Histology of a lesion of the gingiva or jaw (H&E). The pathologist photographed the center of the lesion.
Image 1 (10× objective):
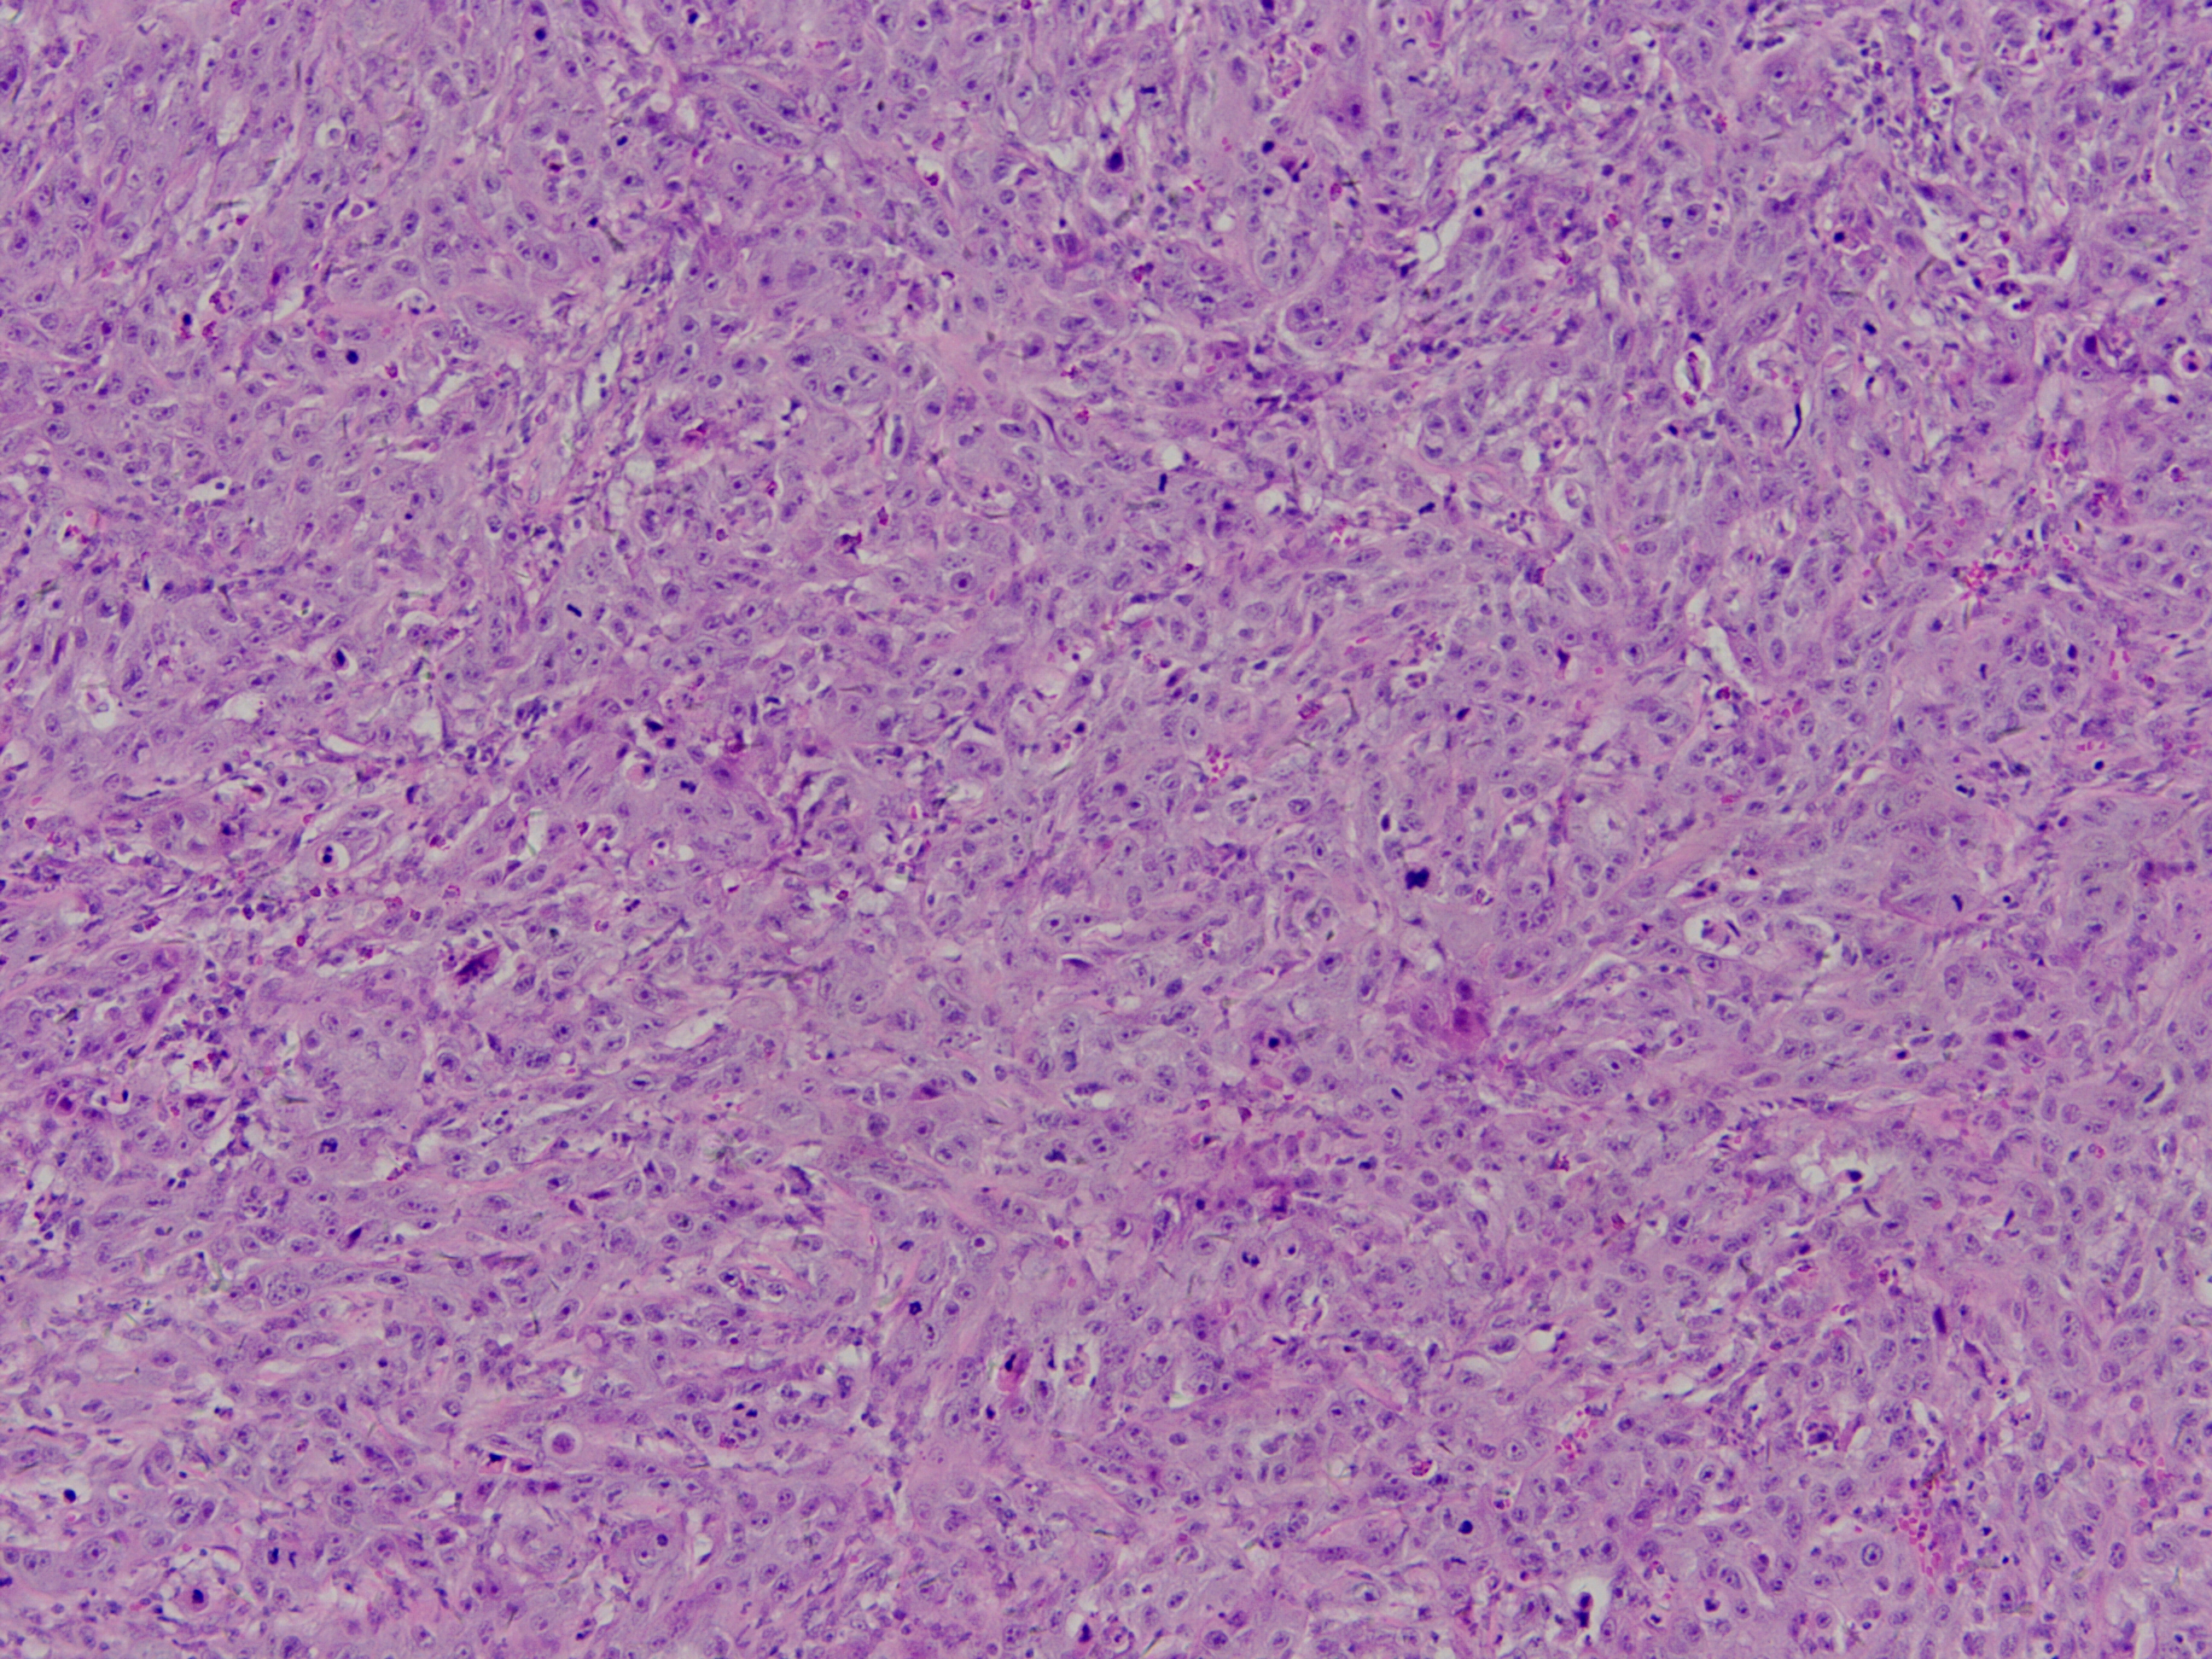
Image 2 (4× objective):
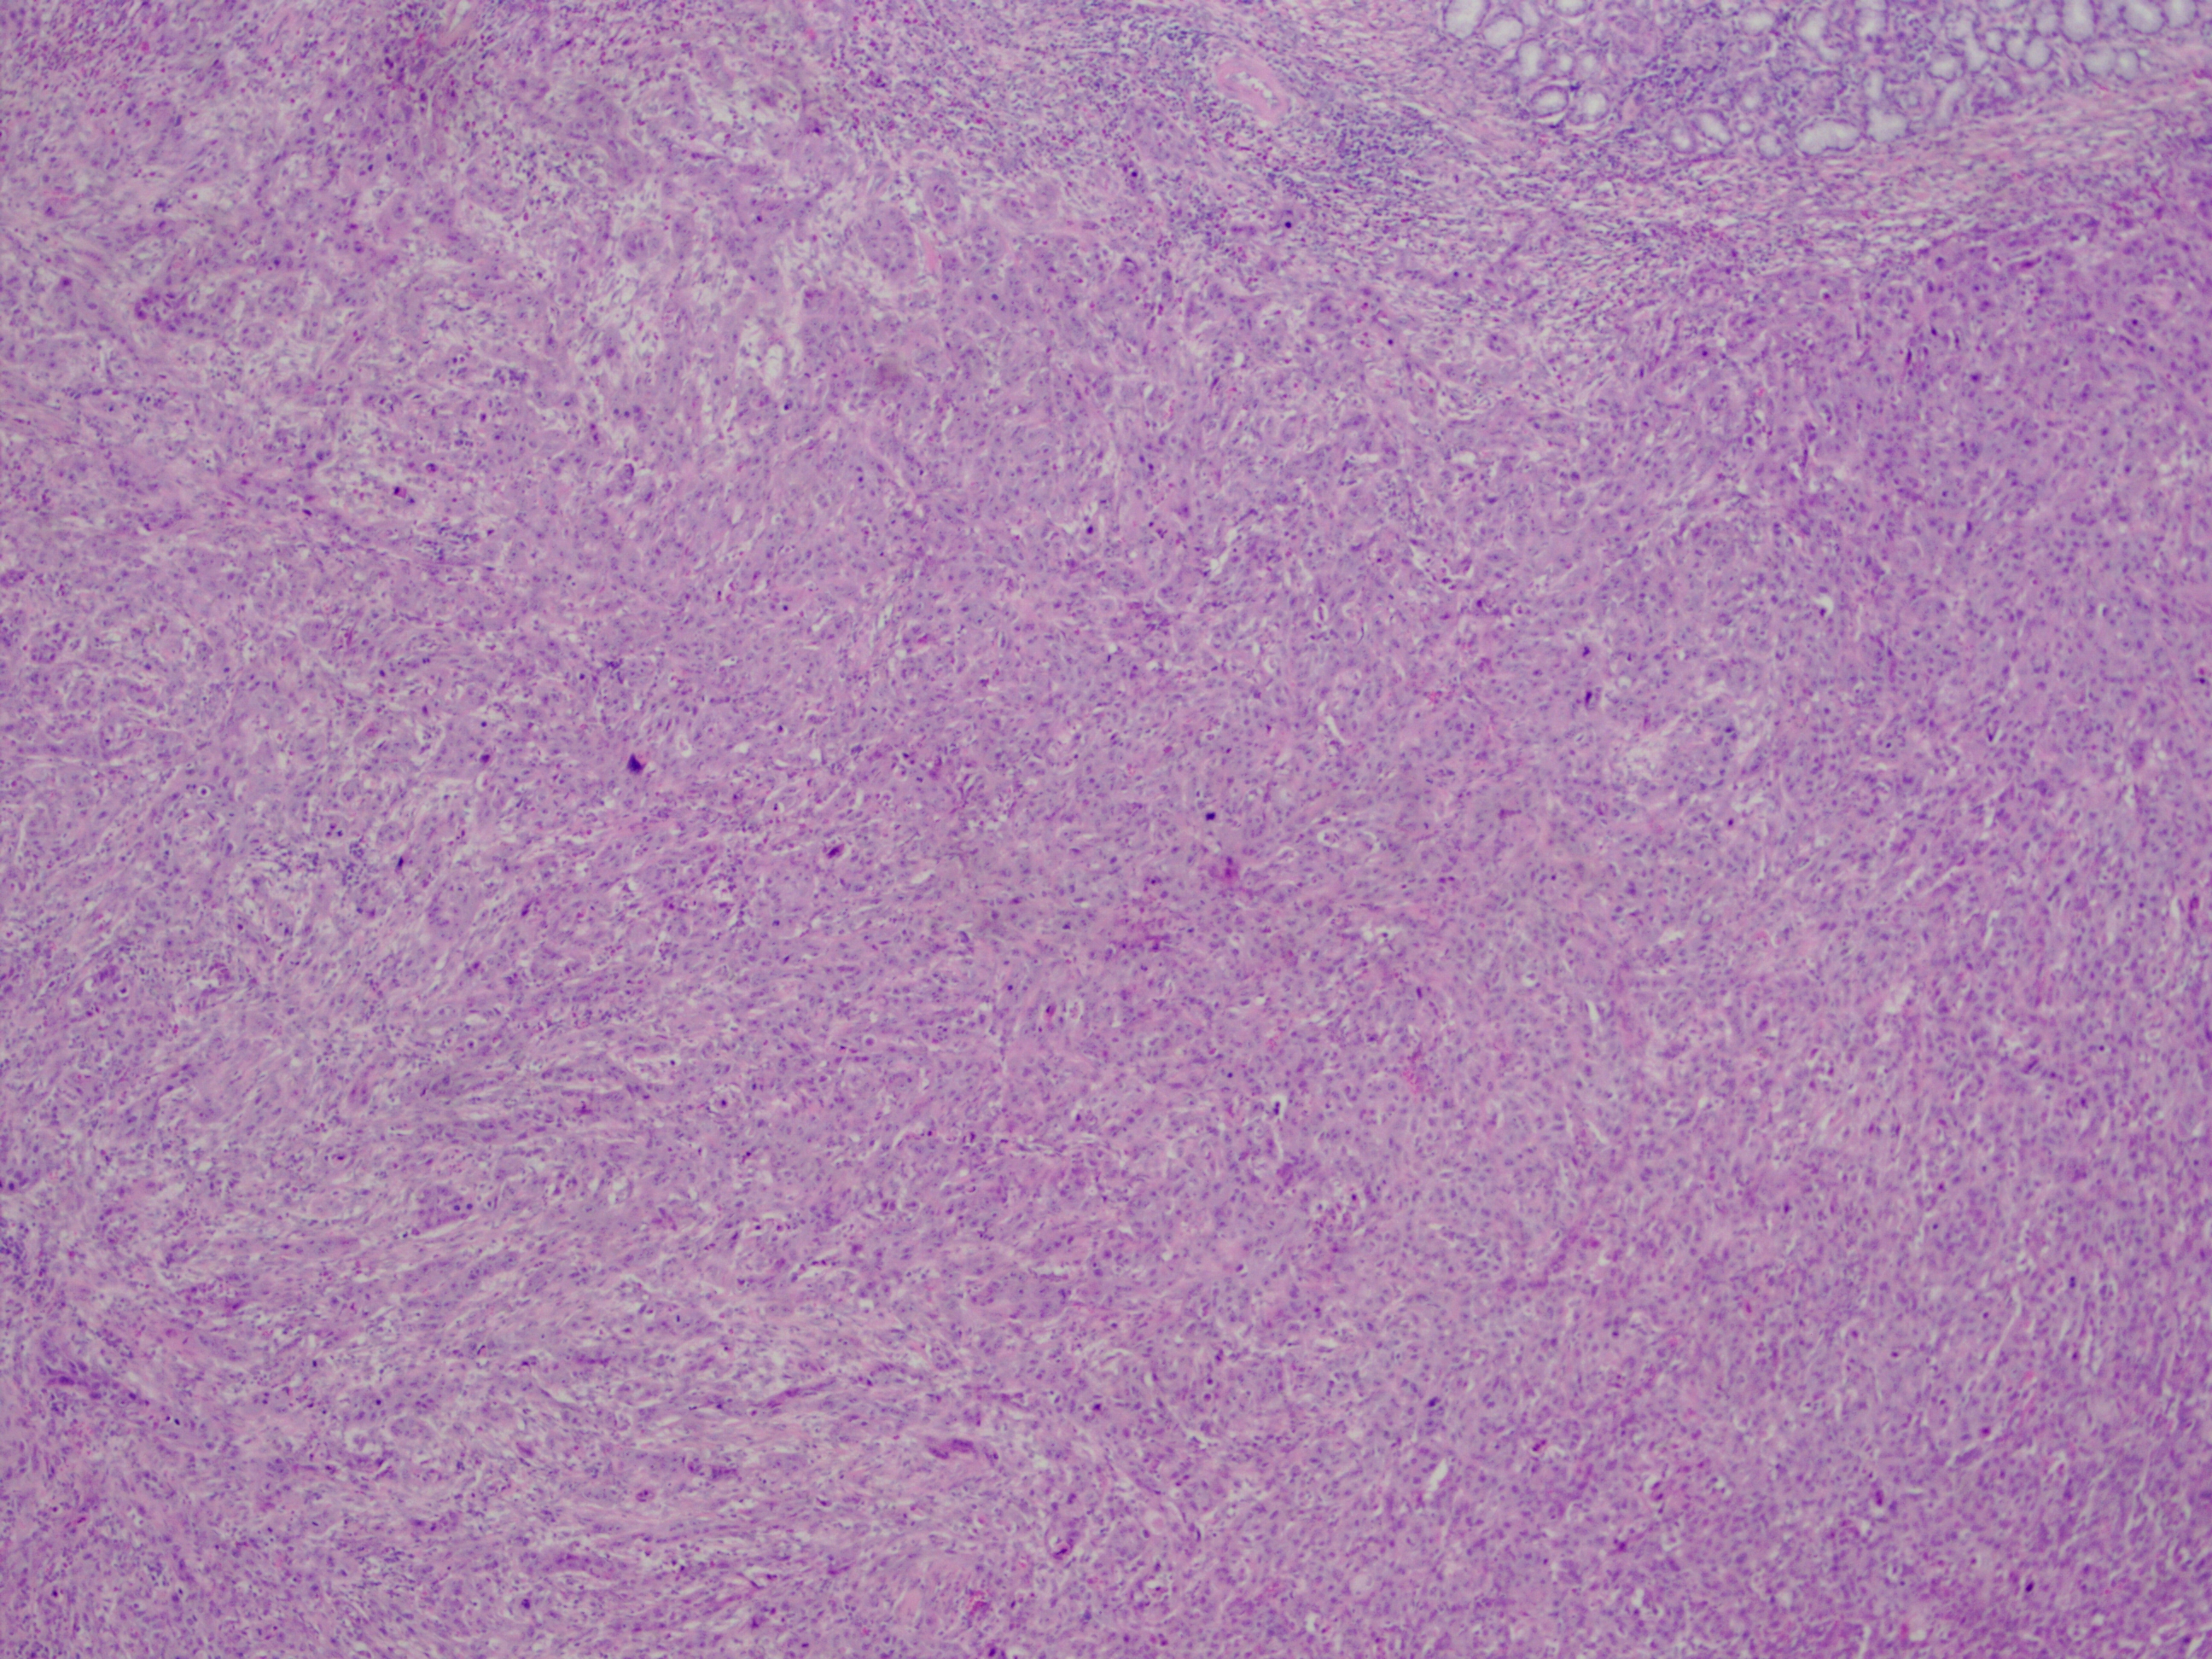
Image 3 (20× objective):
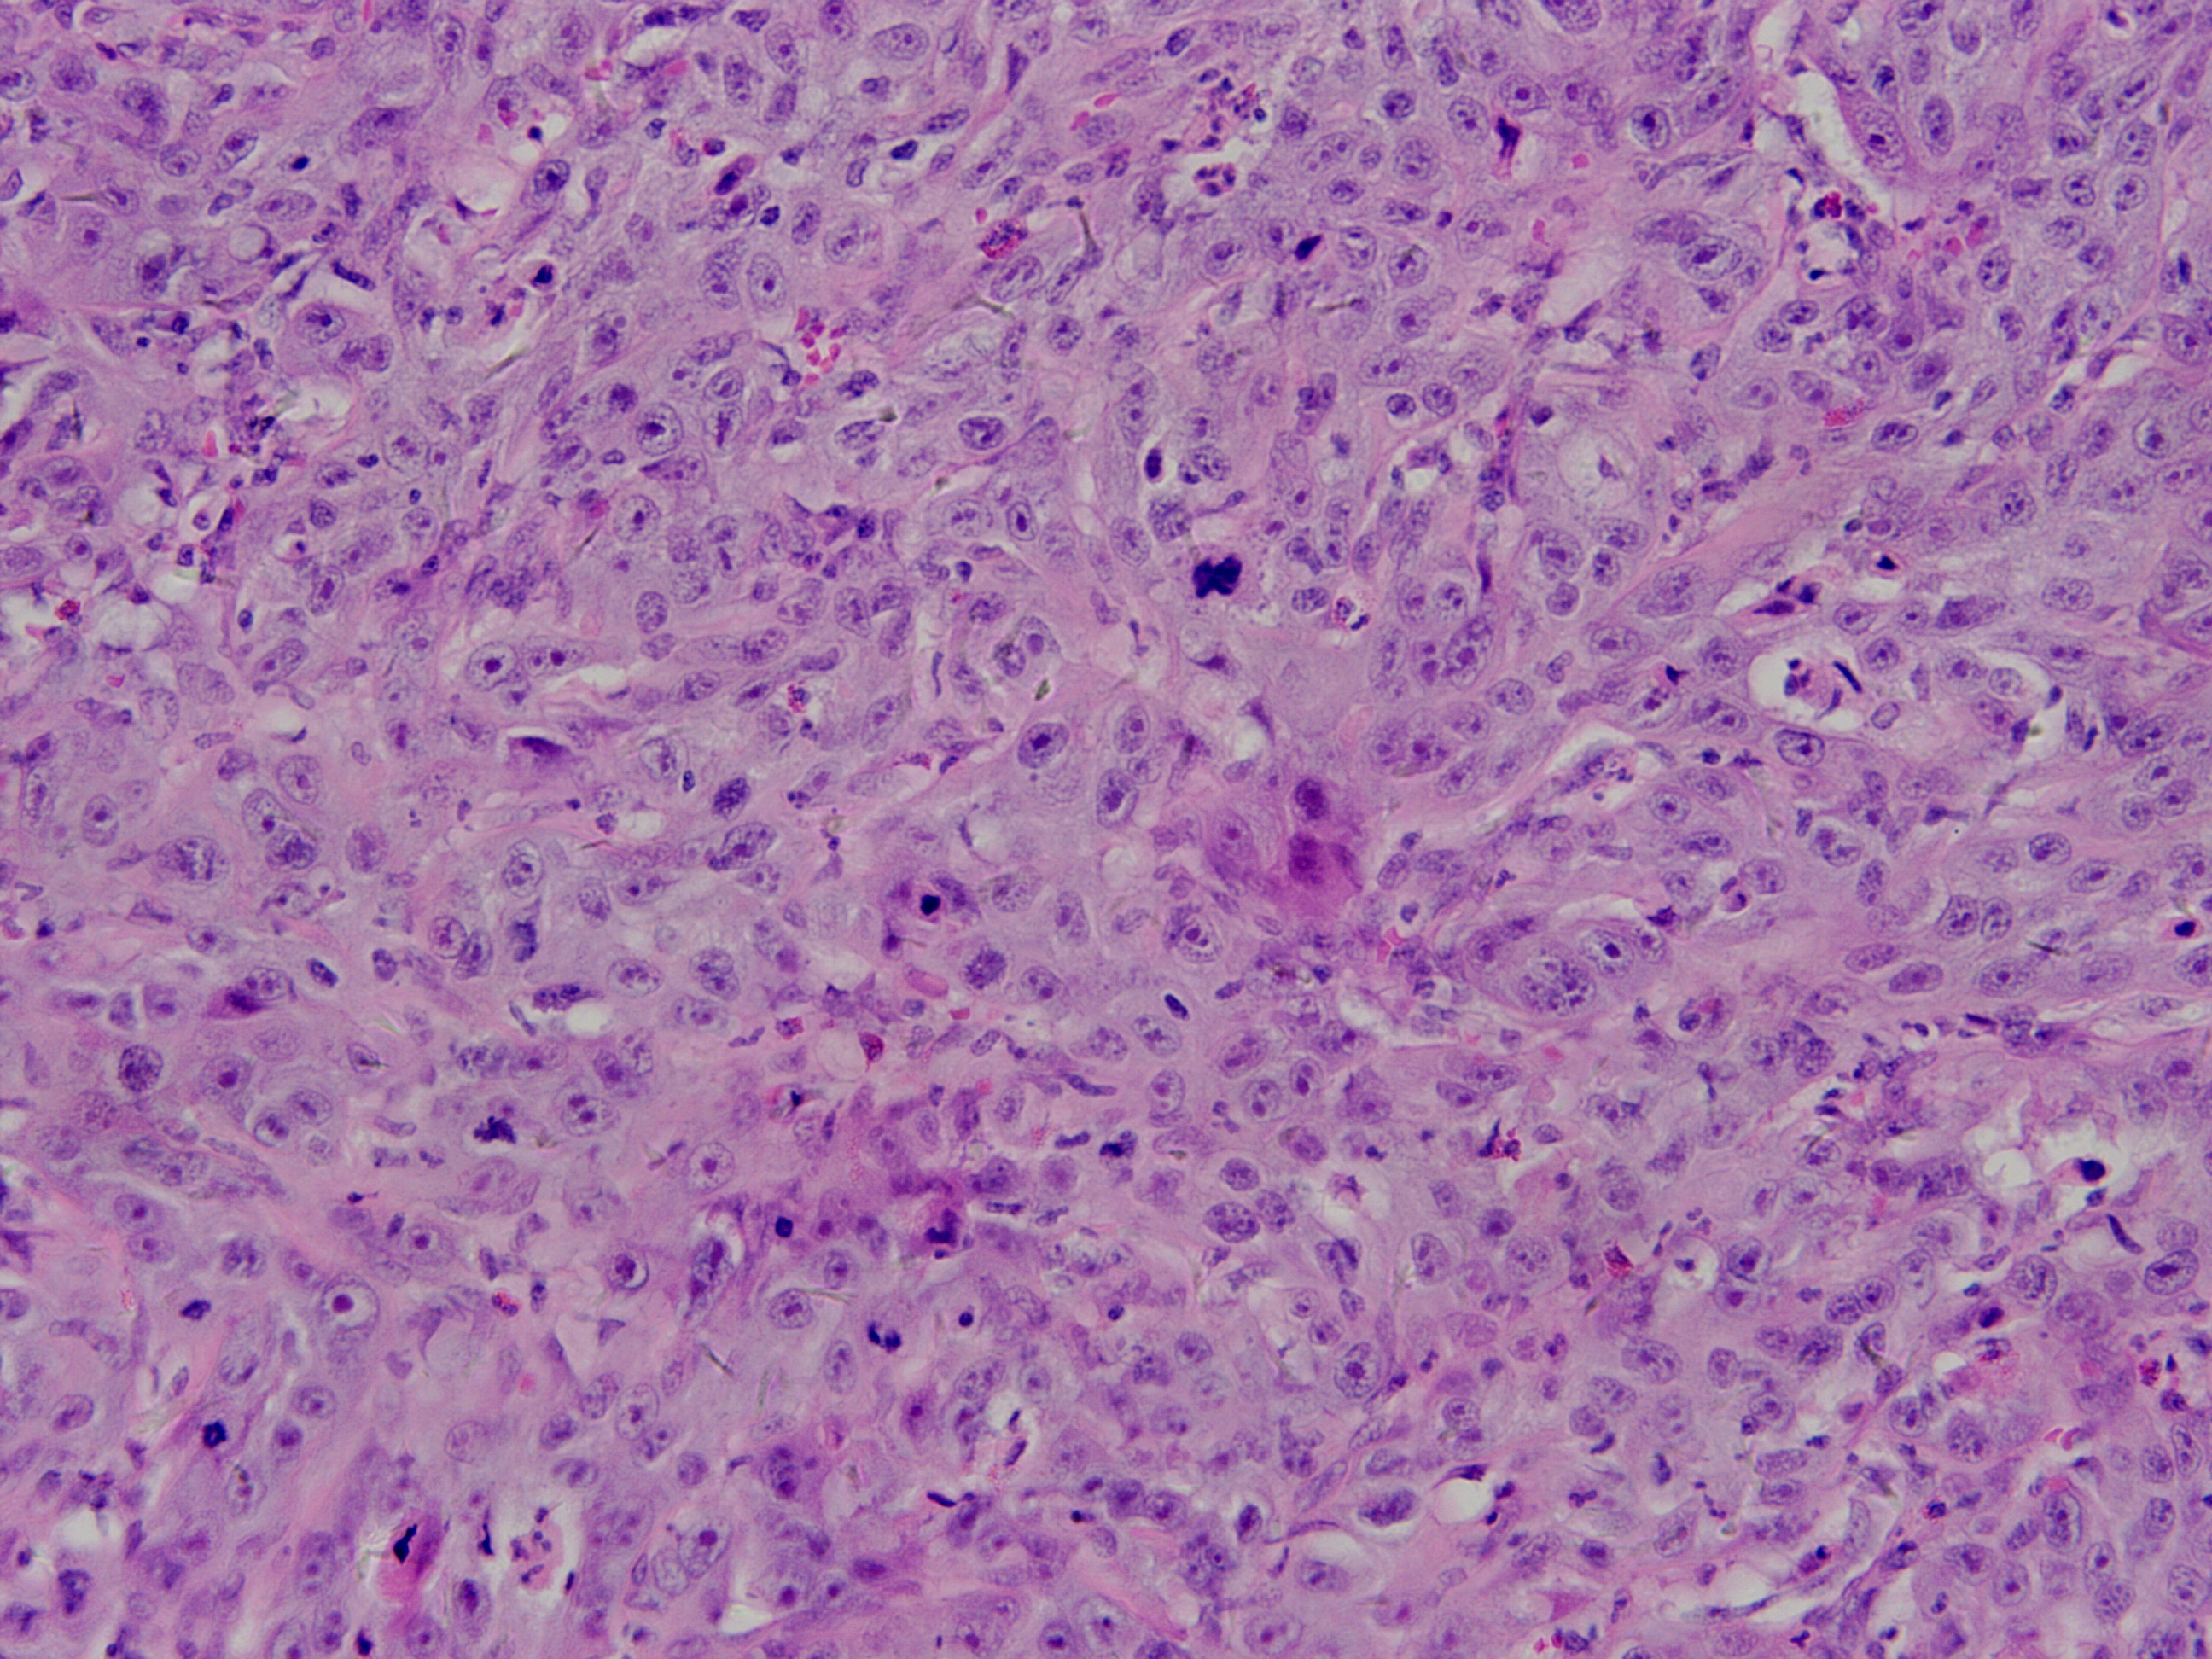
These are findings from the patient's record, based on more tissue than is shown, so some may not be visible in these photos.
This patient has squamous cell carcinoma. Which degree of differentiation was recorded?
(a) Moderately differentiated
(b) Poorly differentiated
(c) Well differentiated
Poorly differentiated (option b).
The record shows no intravascular tumor emboli, perineural invasion or regional lymph node metastasis. The resection margin was clear of tumor.